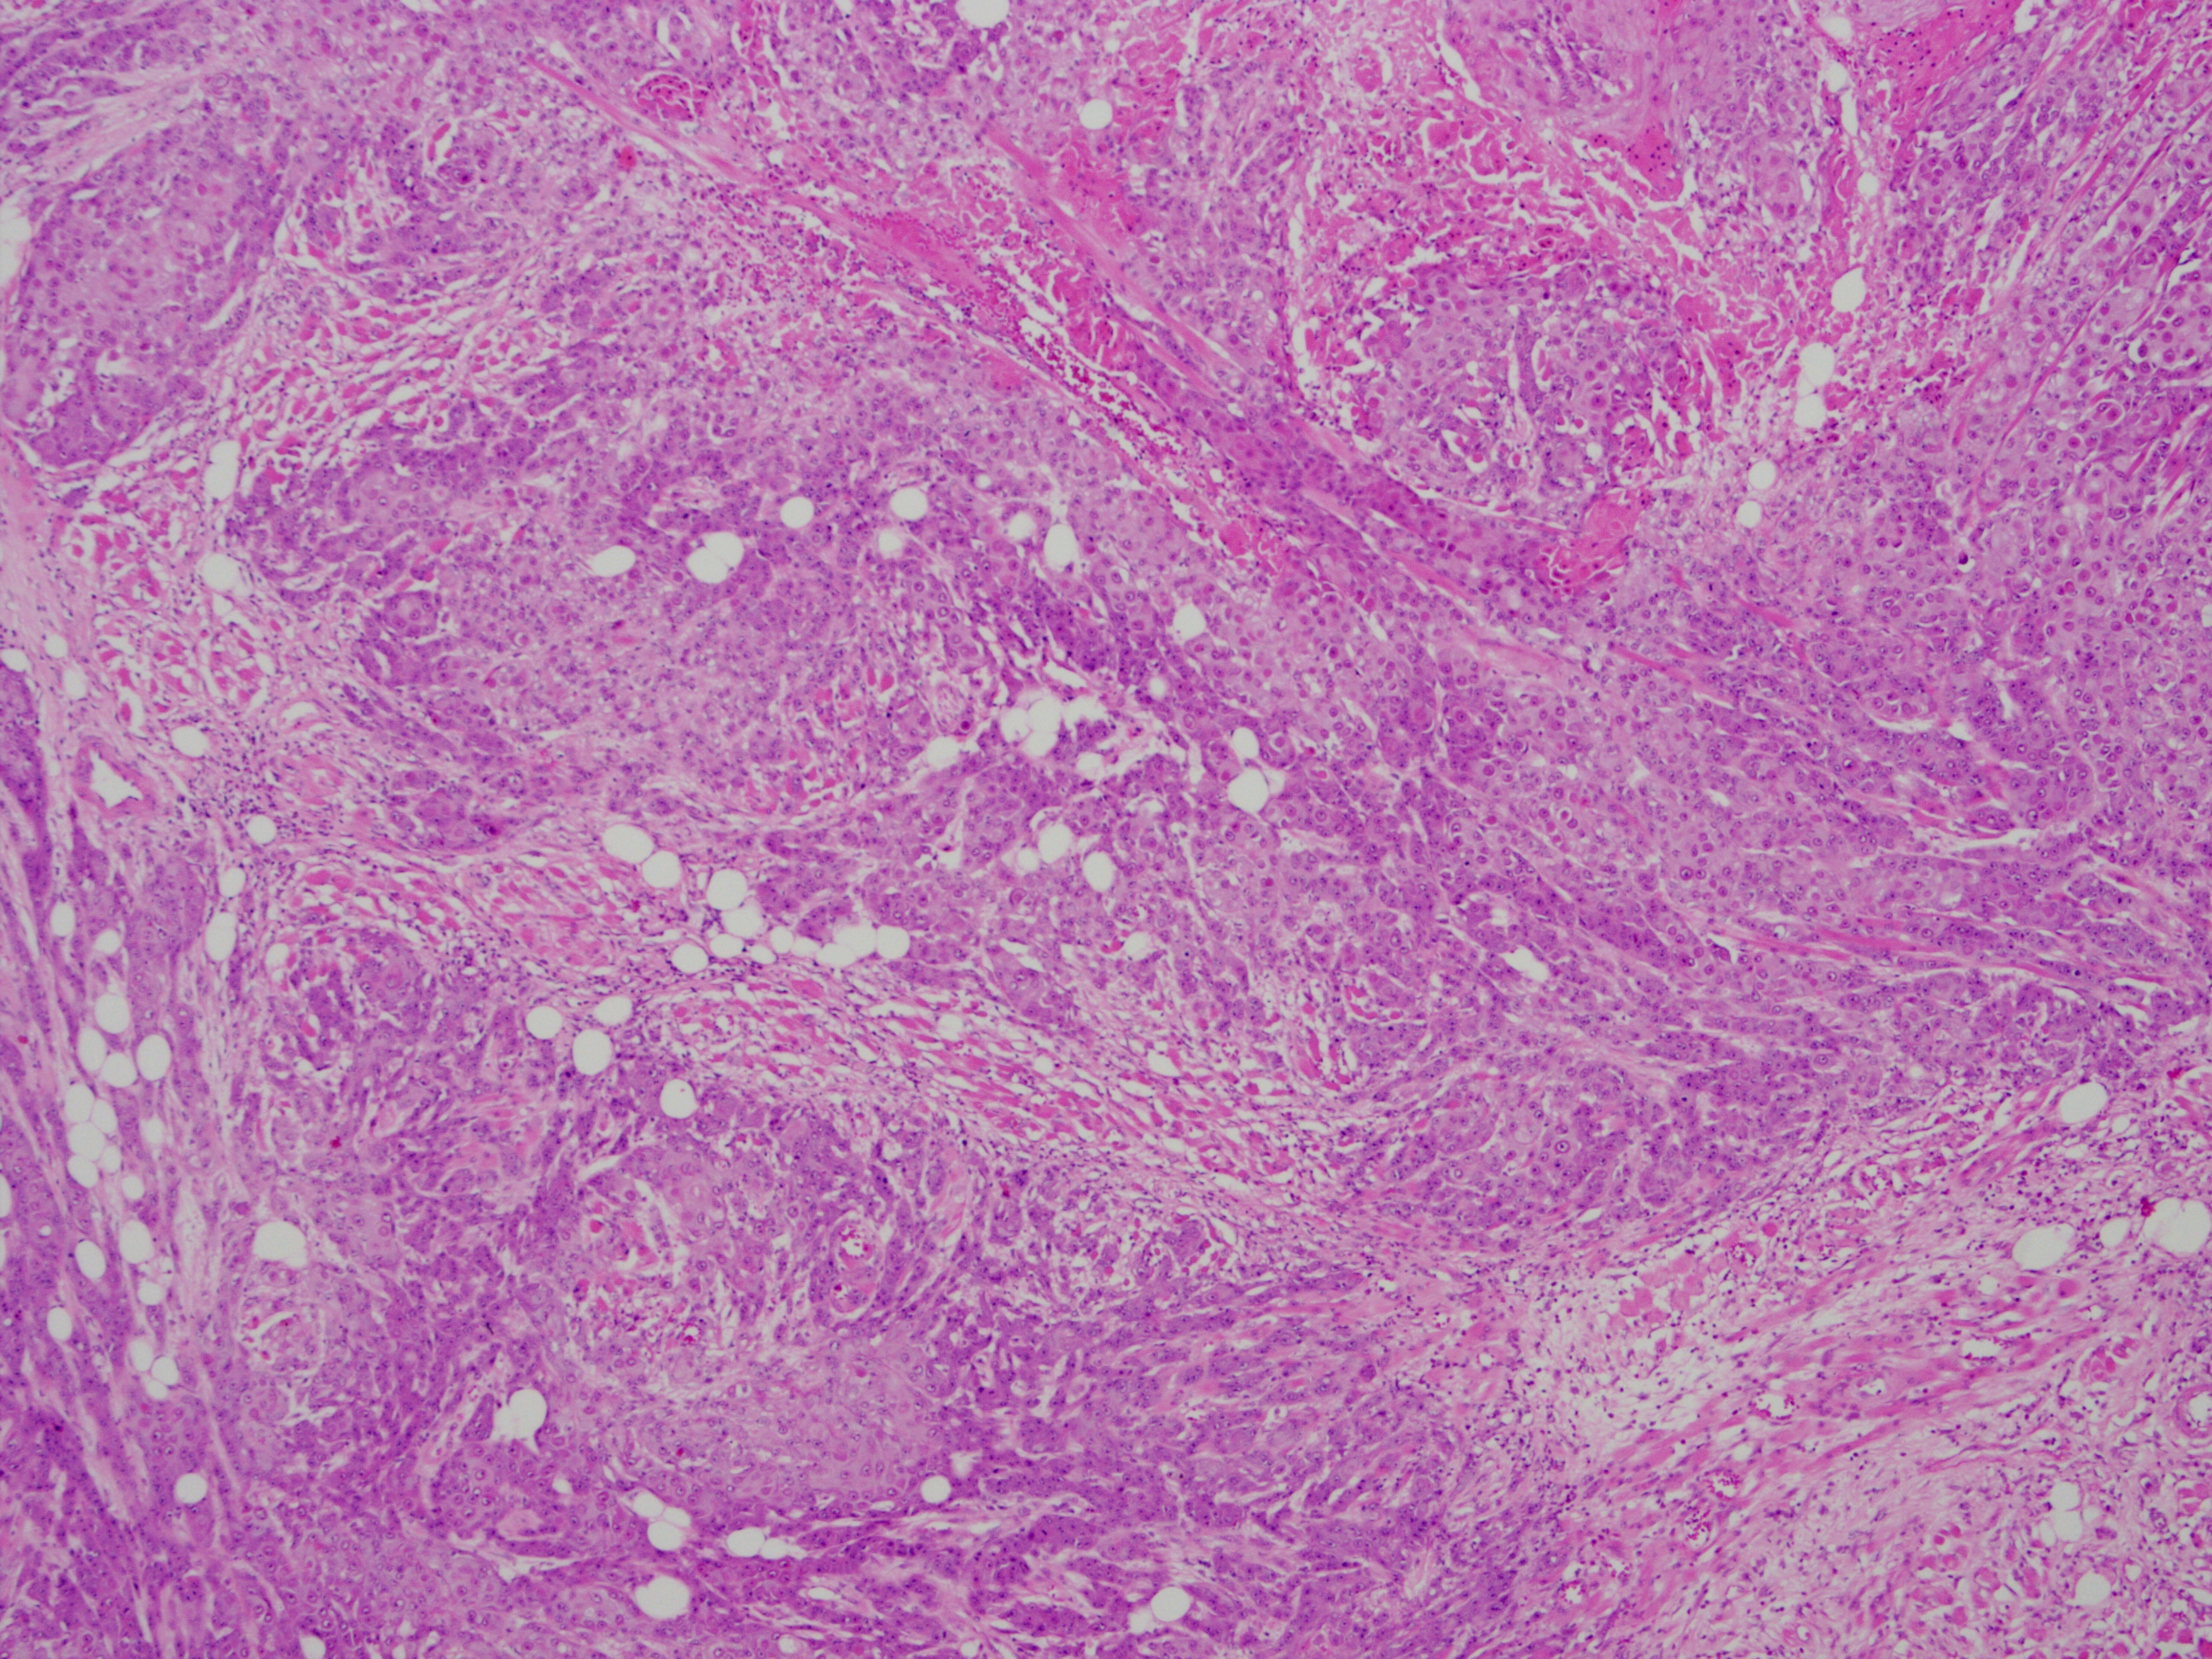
Image 1: H&E stain, original magnification x40.
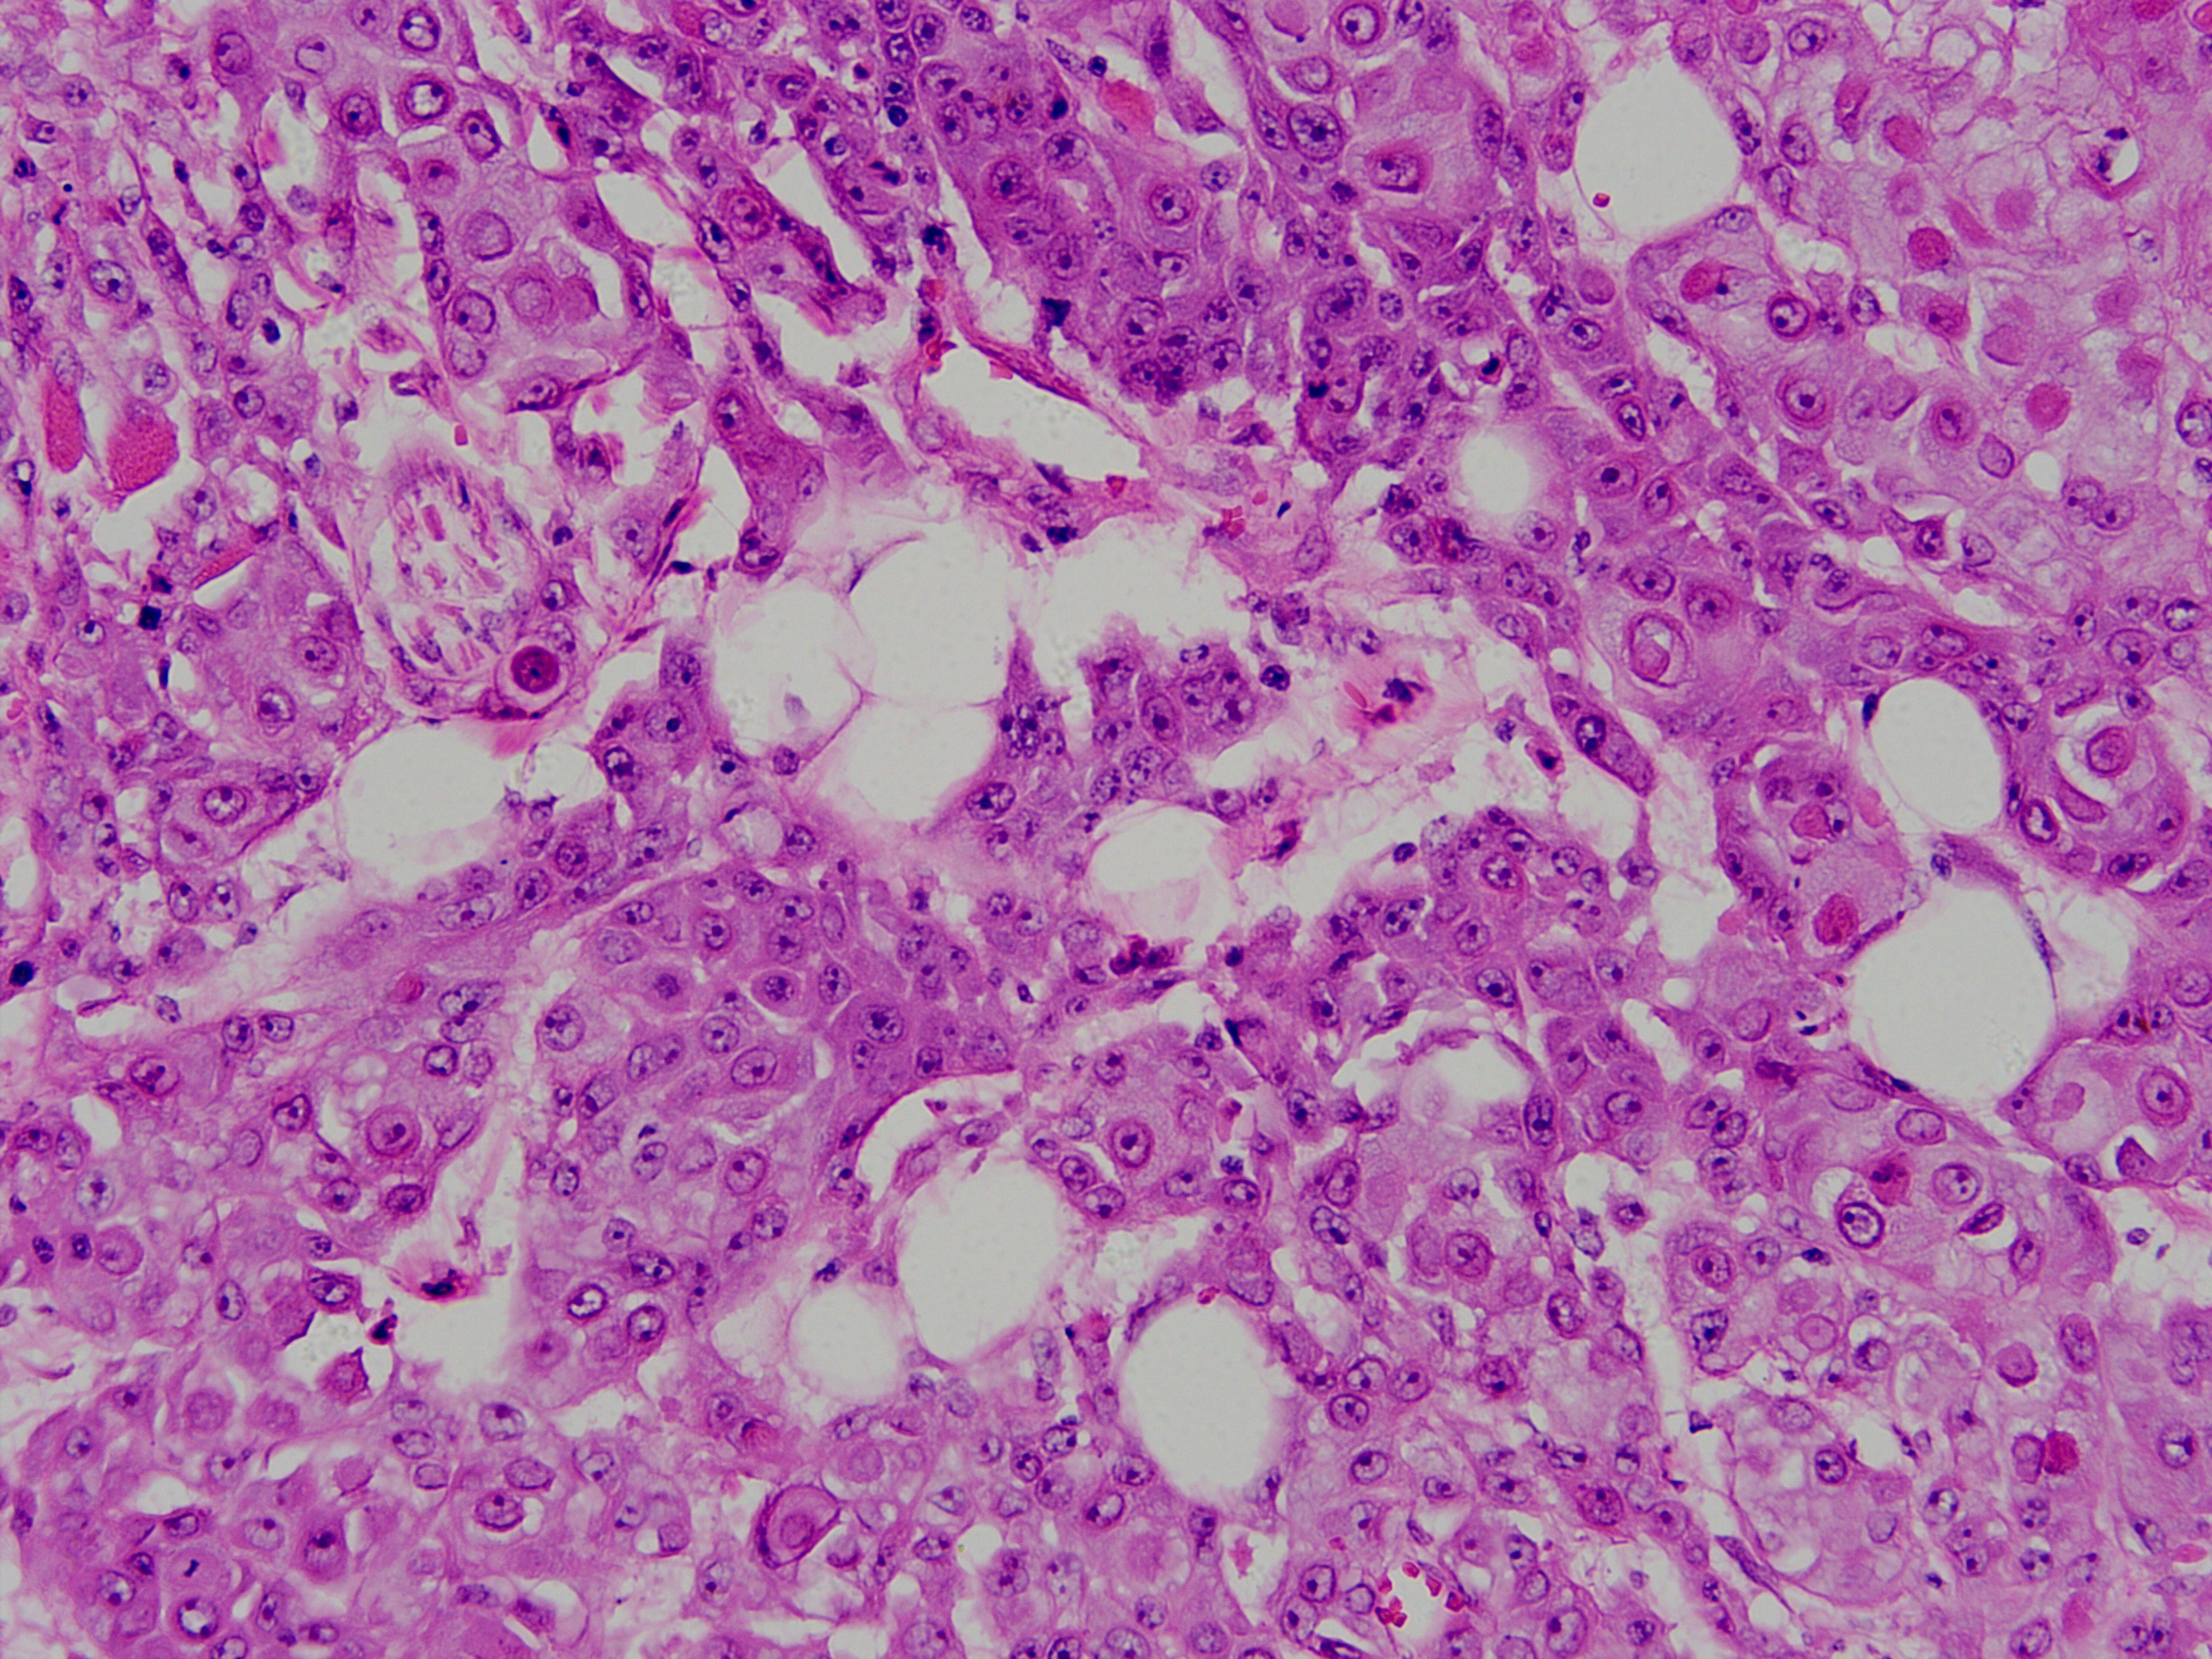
Image 2: H&E stain, original magnification x200.
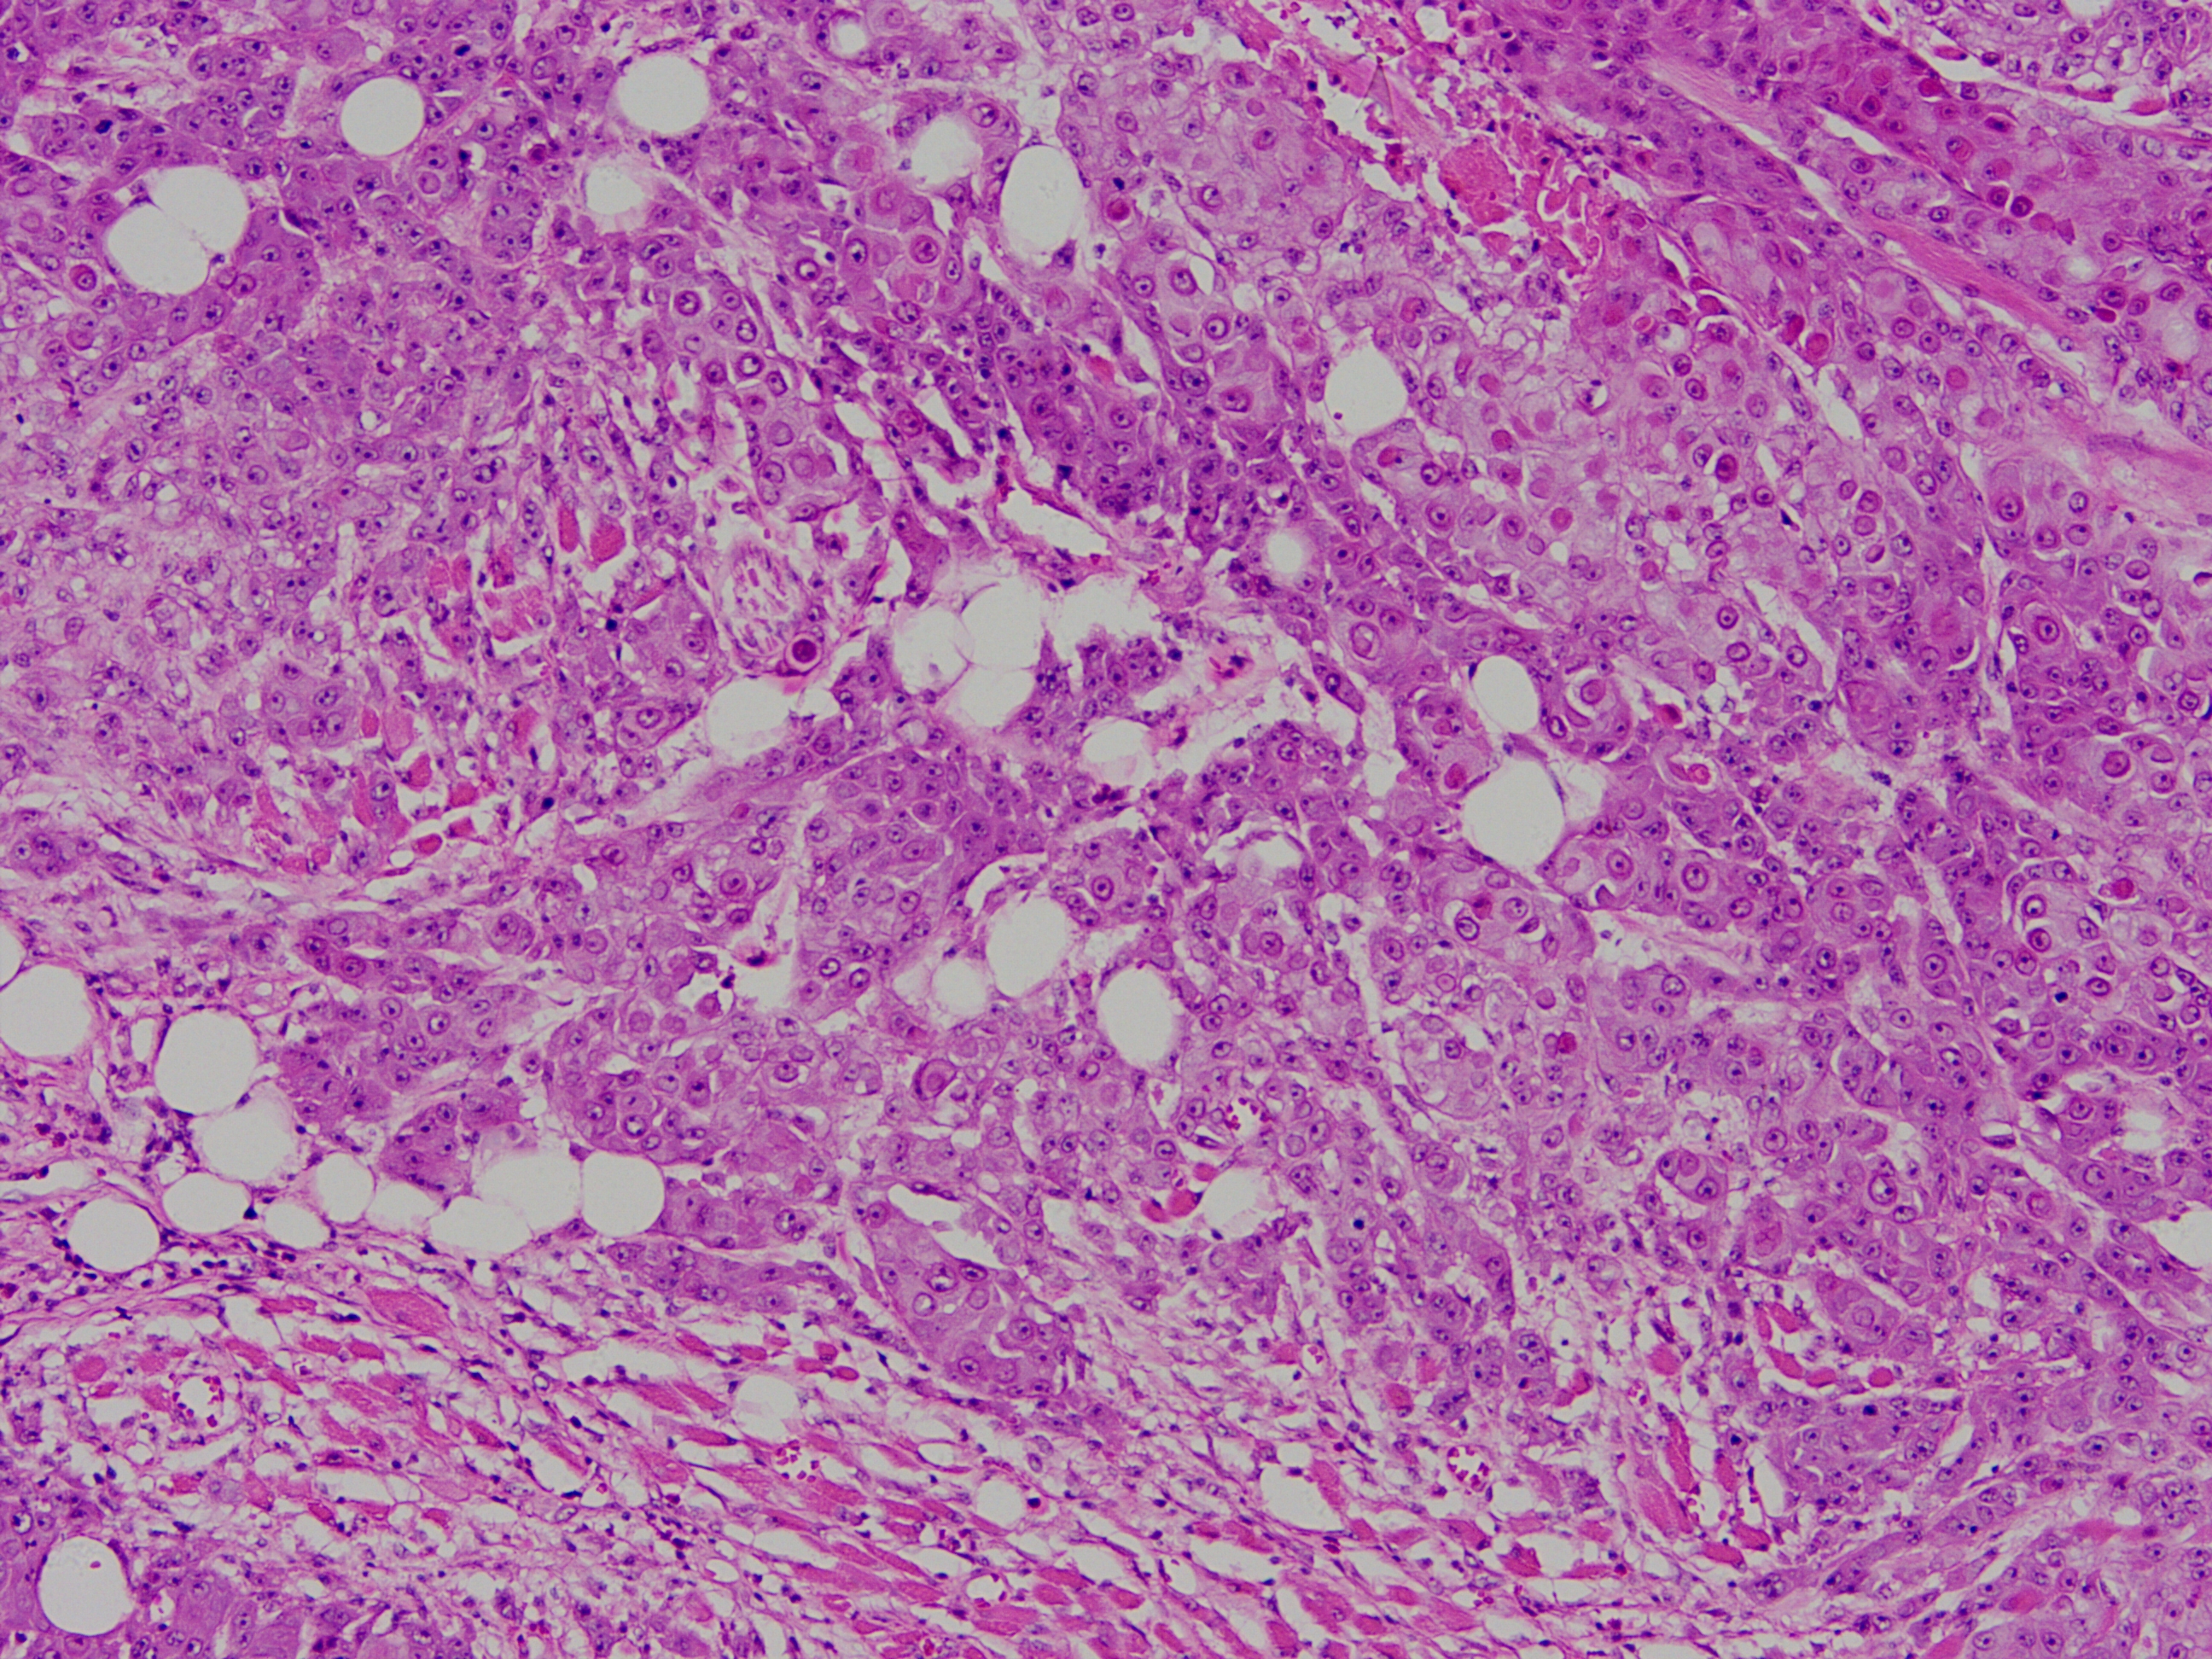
Image 3: H&E stain, original magnification x100.
H&E section from the tongue showing the center of the lesion.
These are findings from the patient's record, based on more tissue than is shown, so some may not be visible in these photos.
The tumor was diagnosed as squamous cell carcinoma, moderately differentiated. Recorded findings include perineural invasion, vascular invasion and metastasis to head and neck lymph nodes. The surgical margin was recorded as clear of tumor.